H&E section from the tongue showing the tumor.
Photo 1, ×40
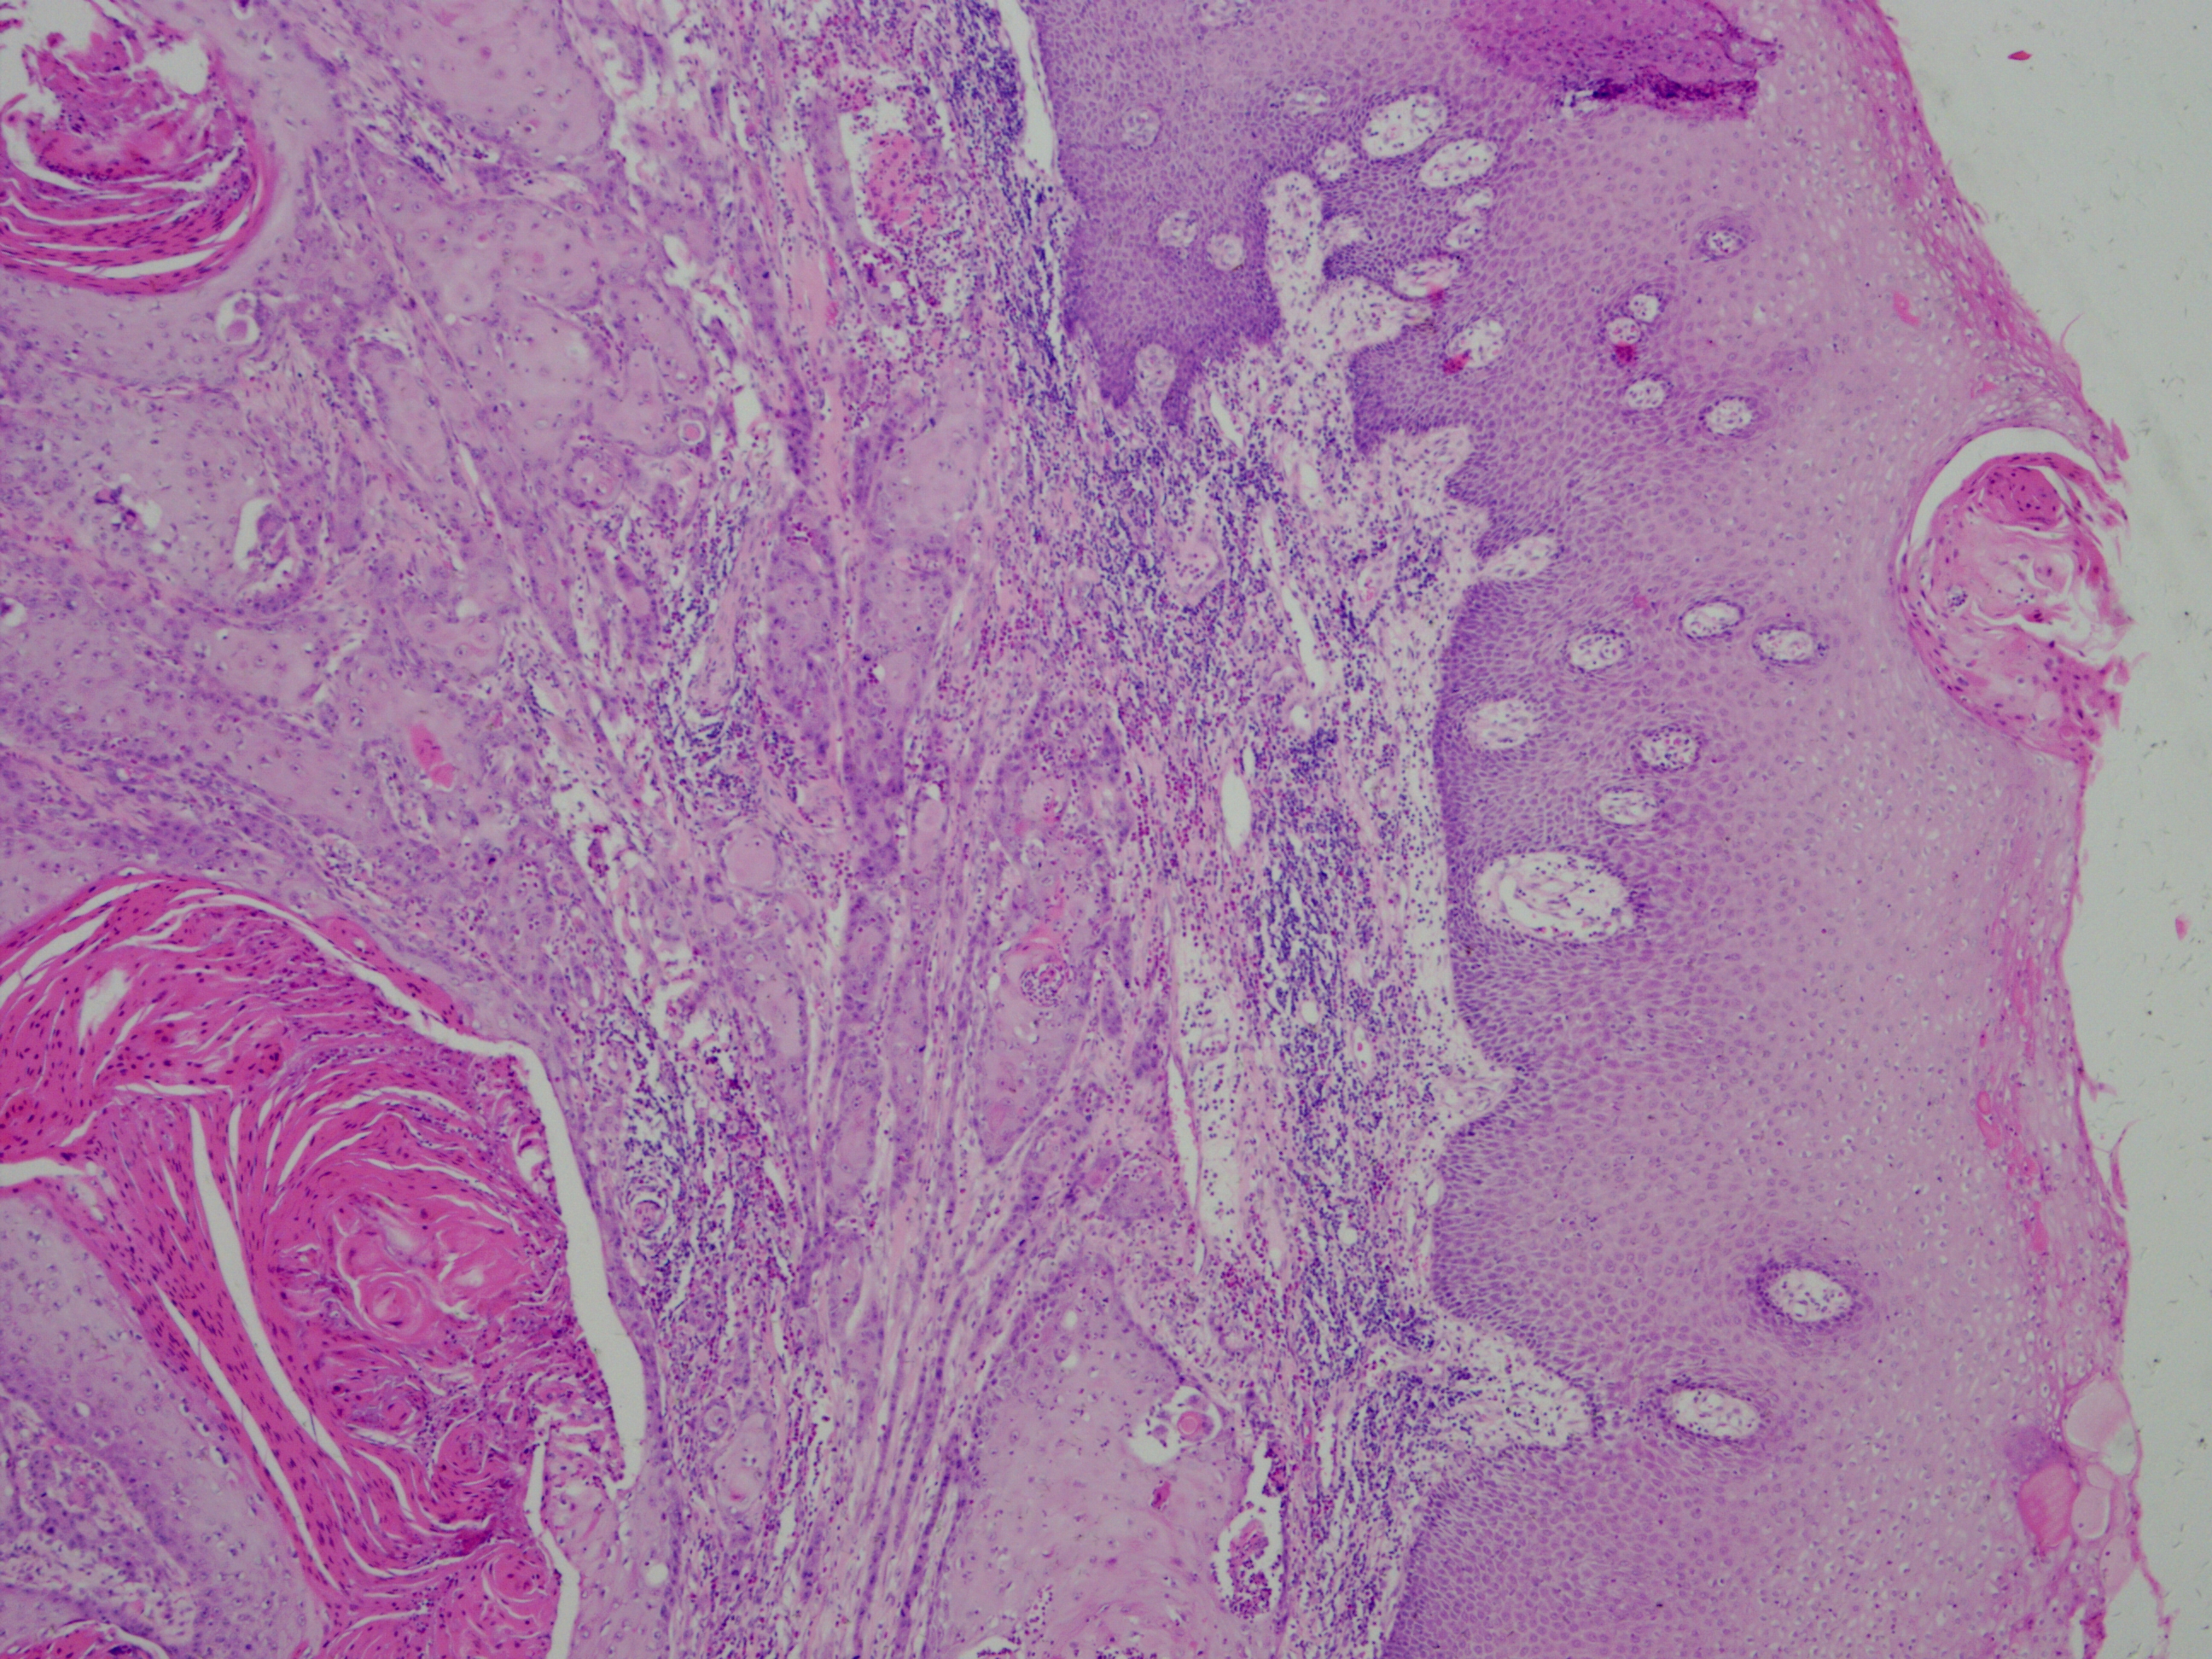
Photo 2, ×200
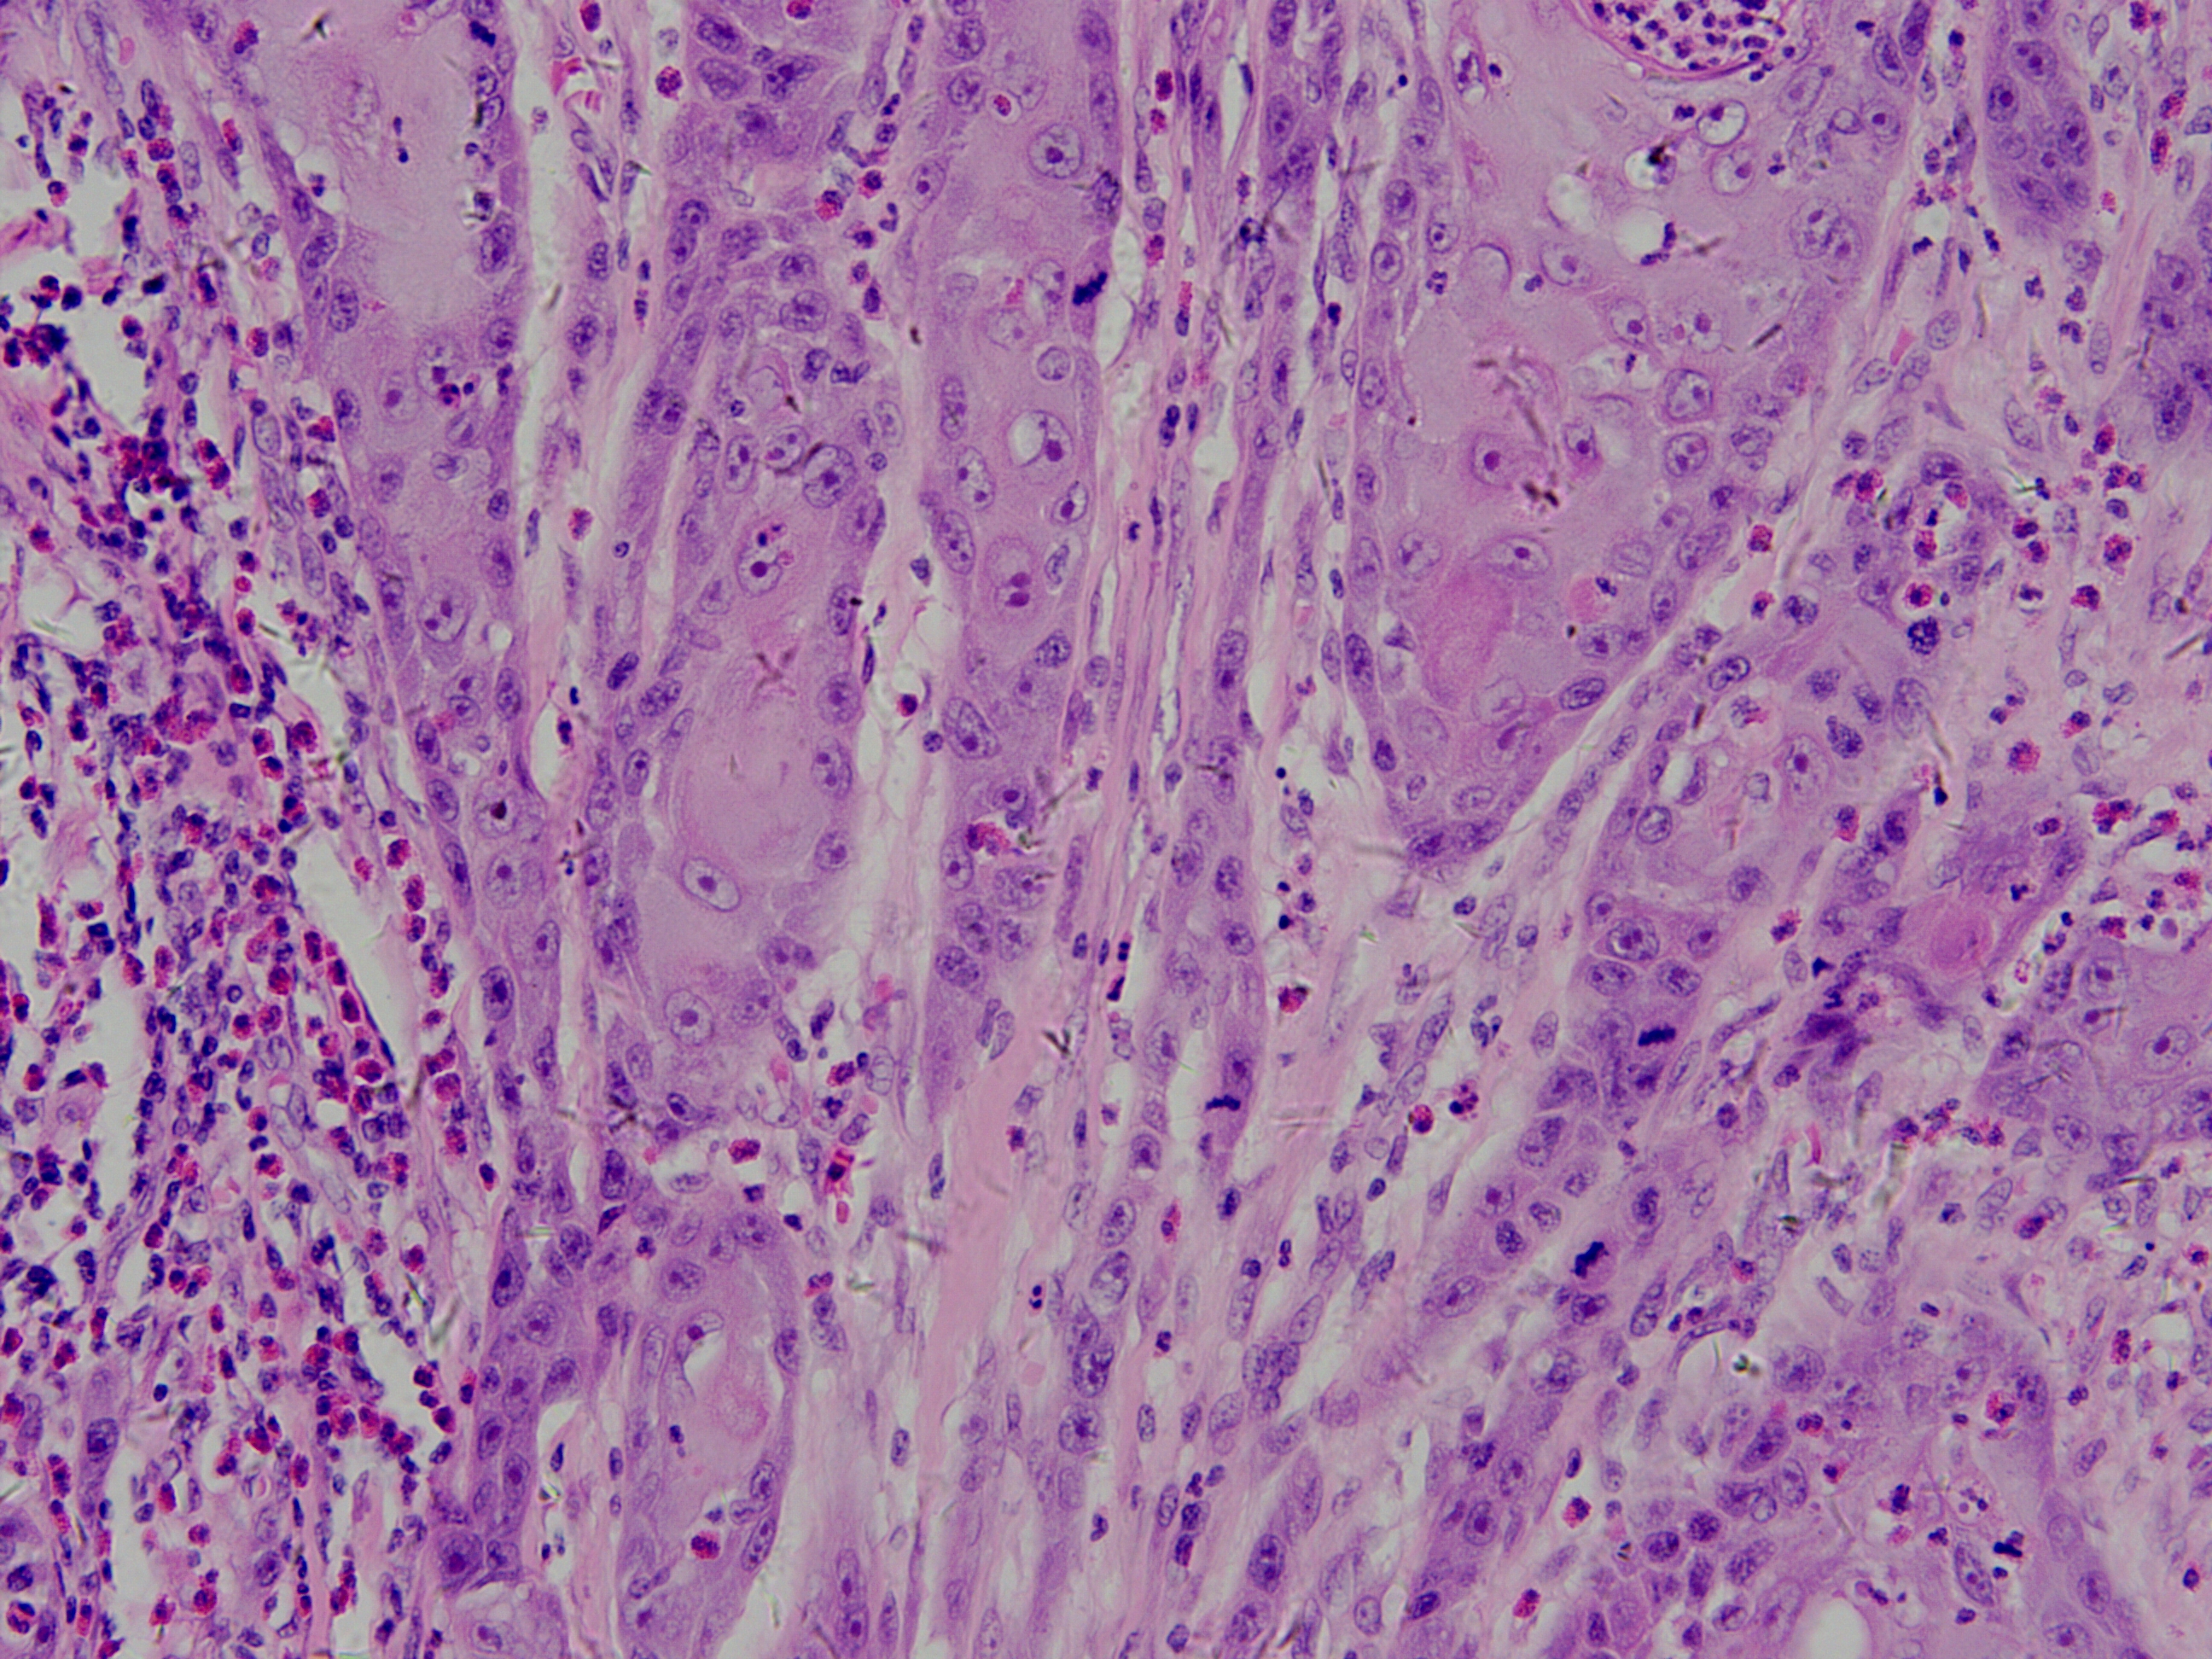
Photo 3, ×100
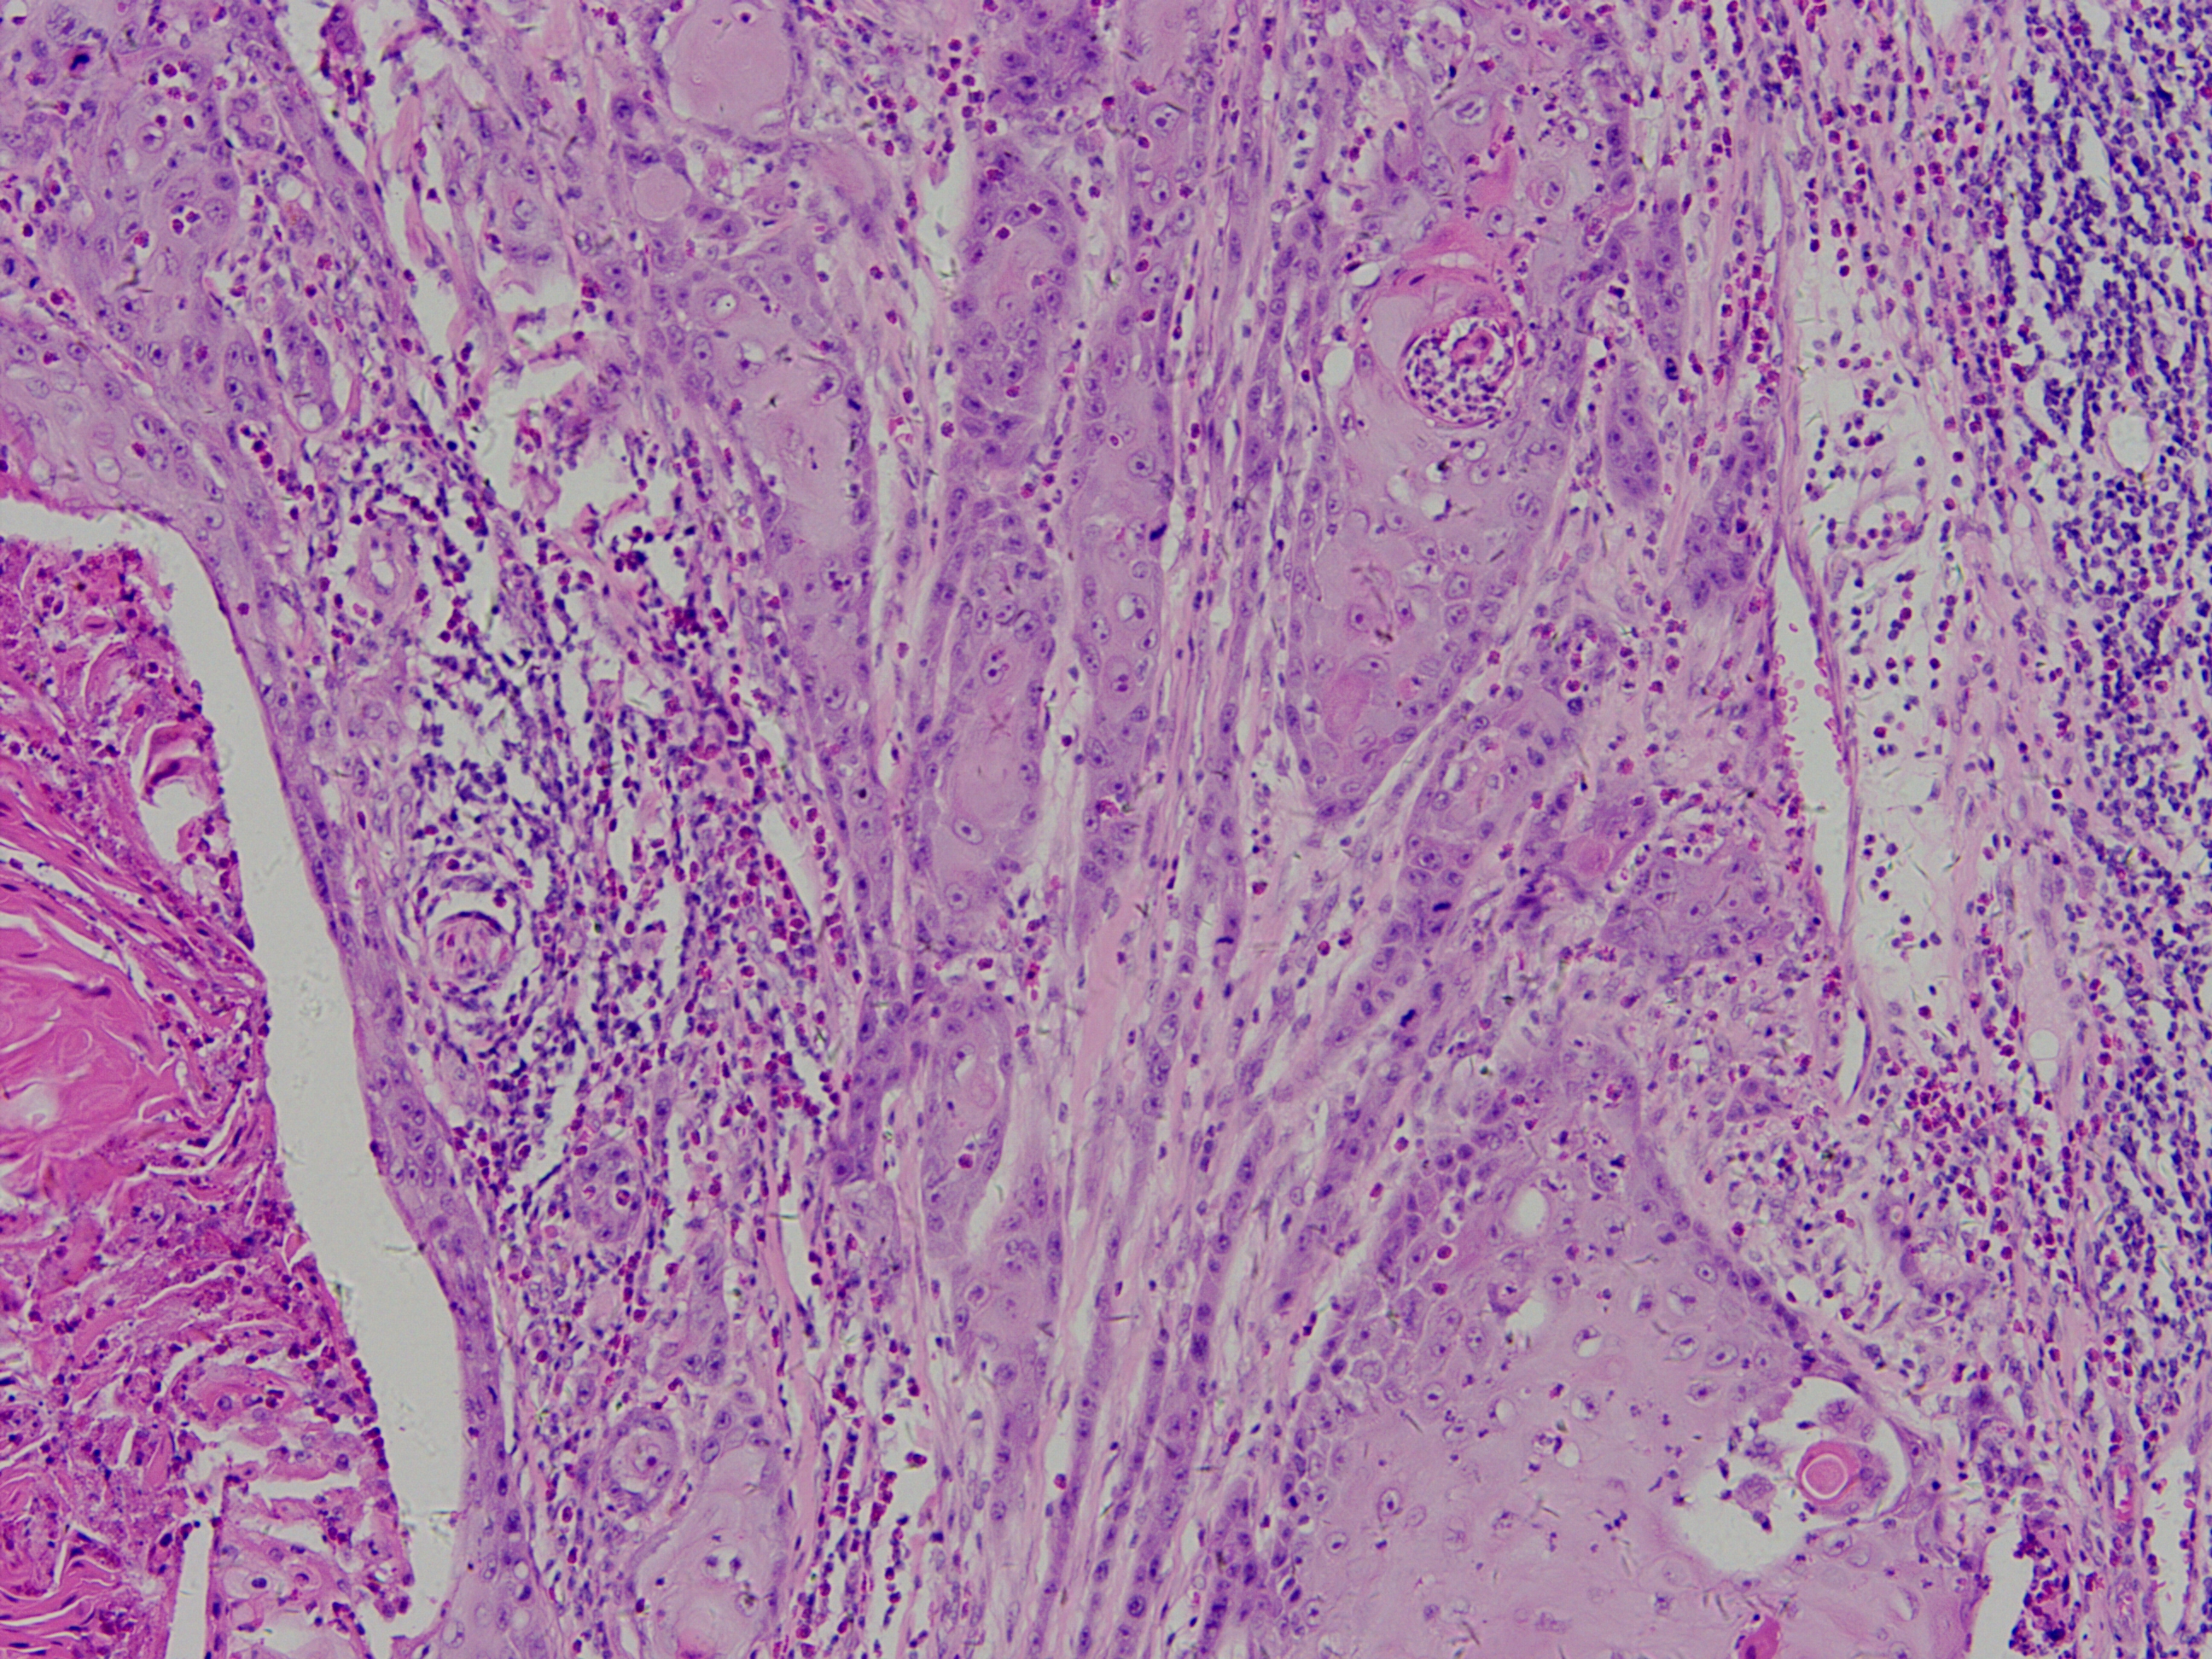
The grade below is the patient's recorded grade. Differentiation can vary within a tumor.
The recorded diagnosis is squamous cell carcinoma, well differentiated.